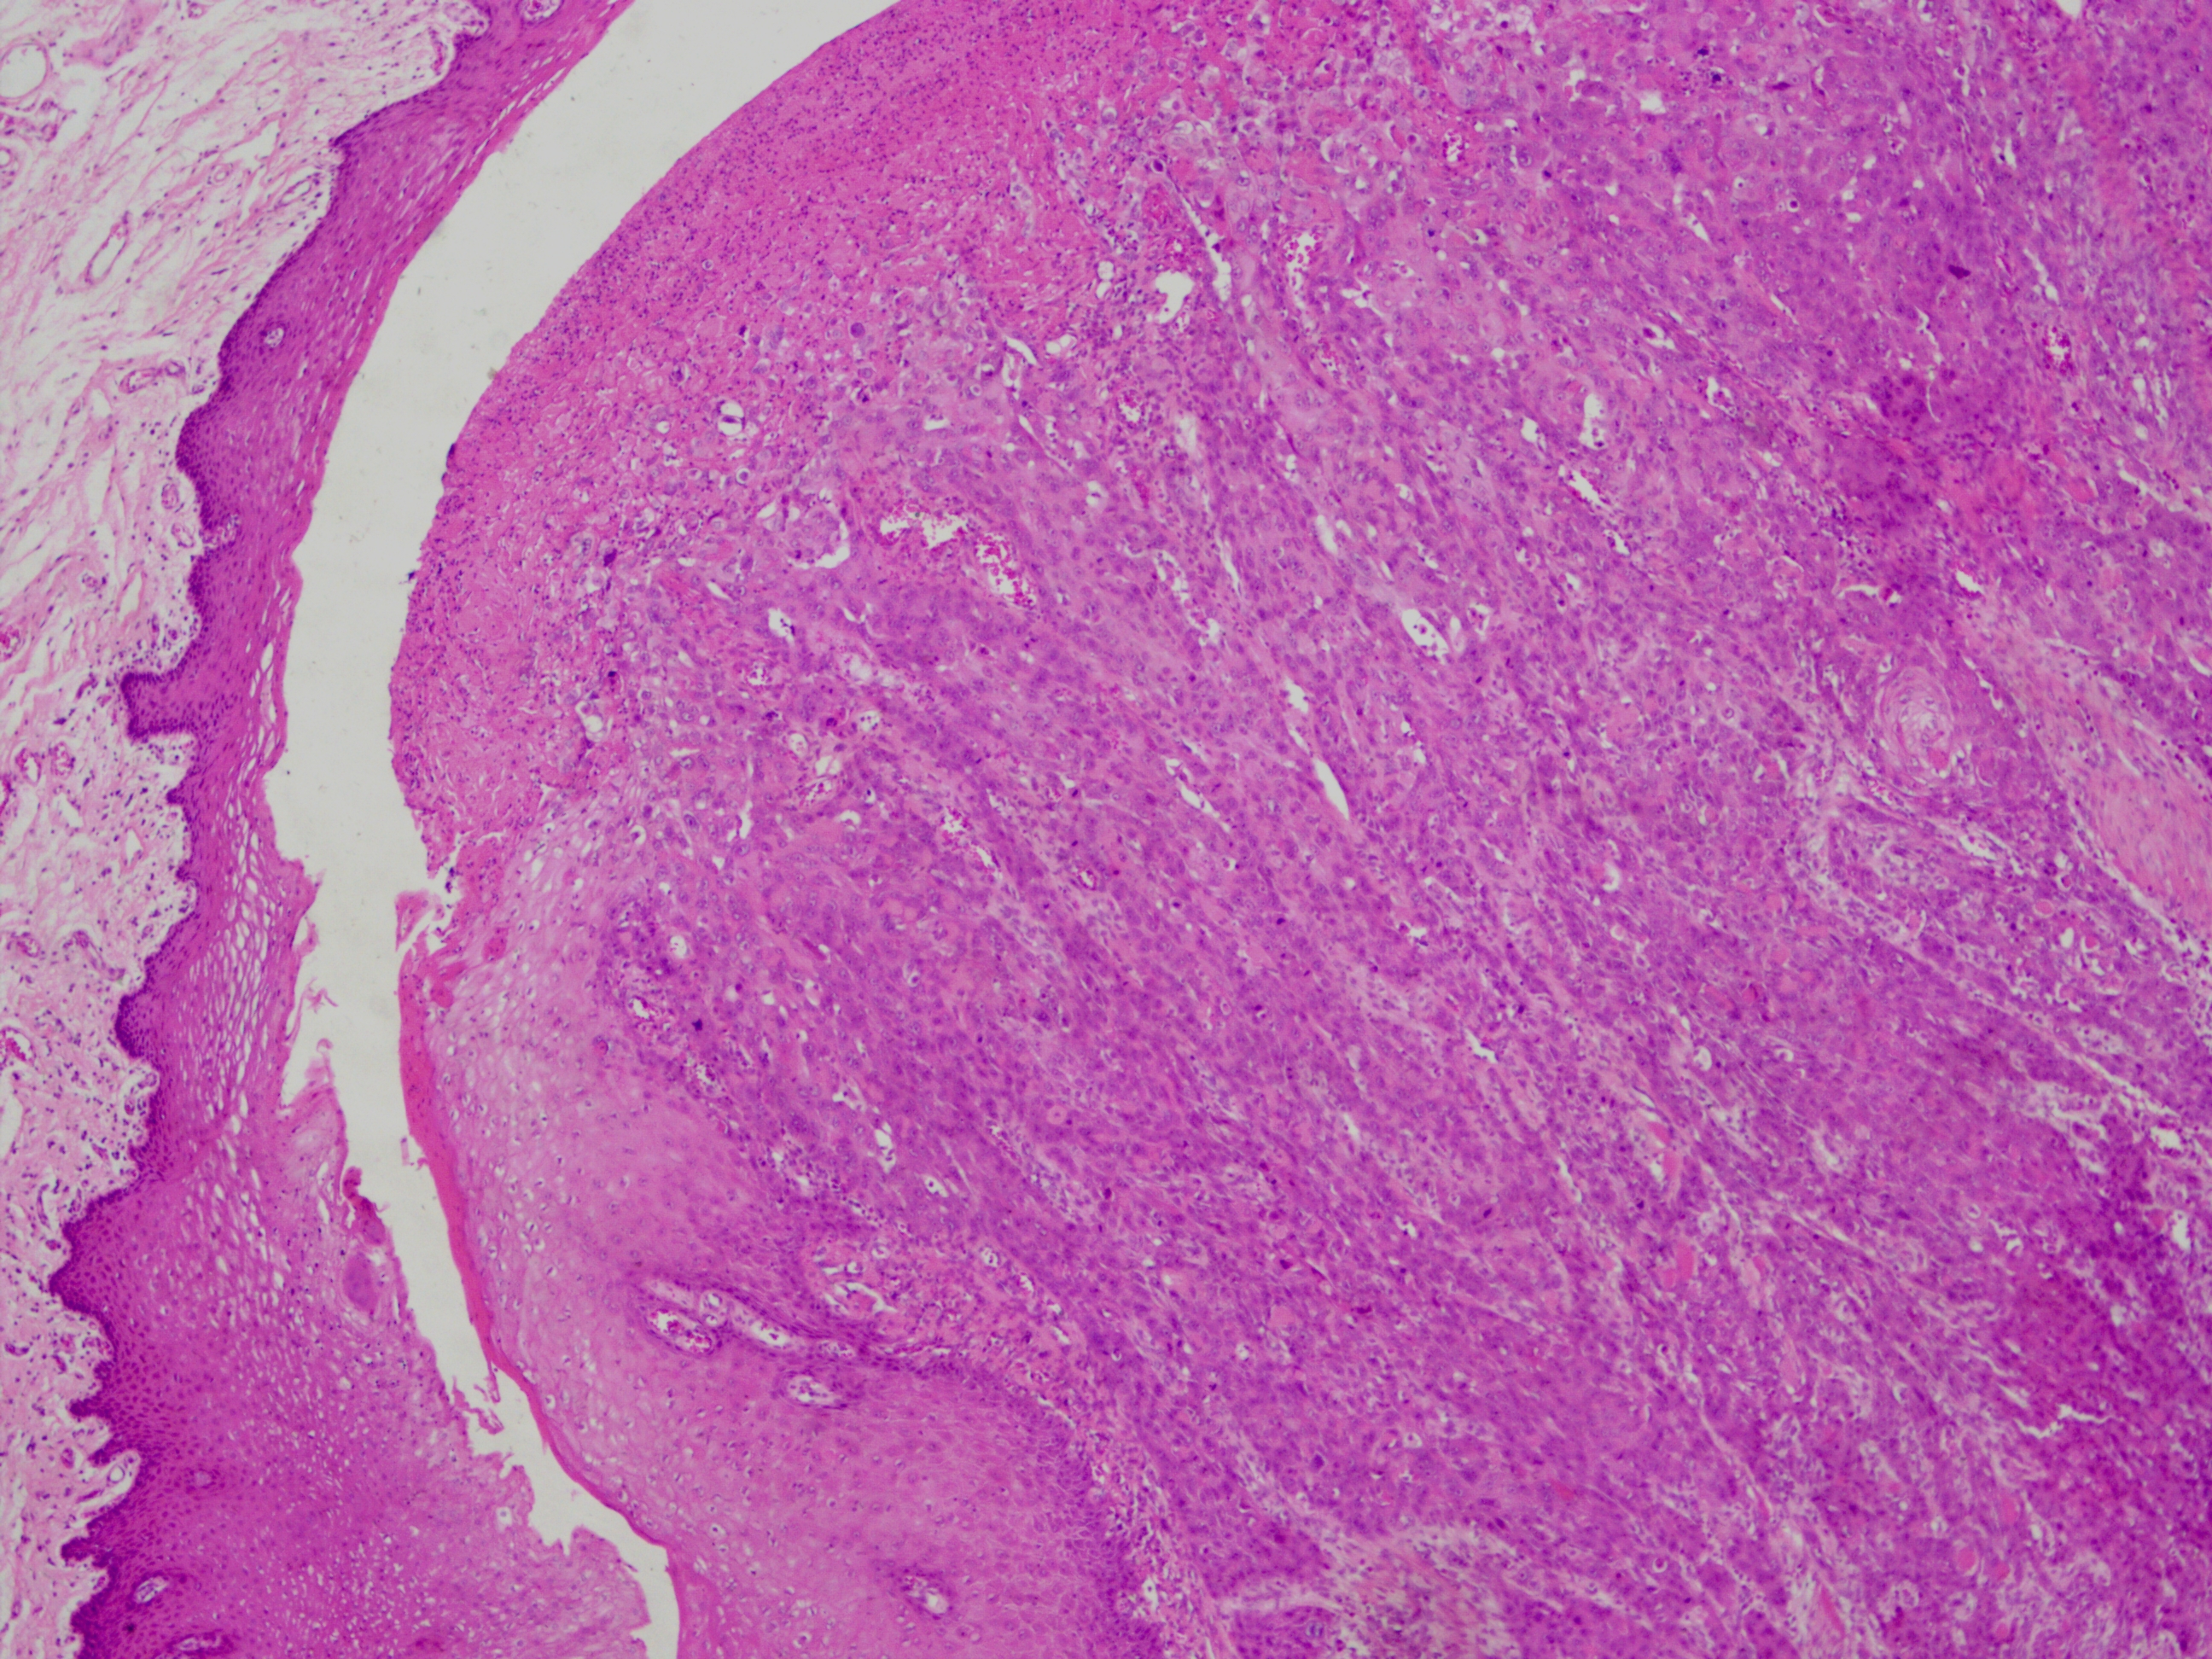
Figure 1. H&E, ×40.
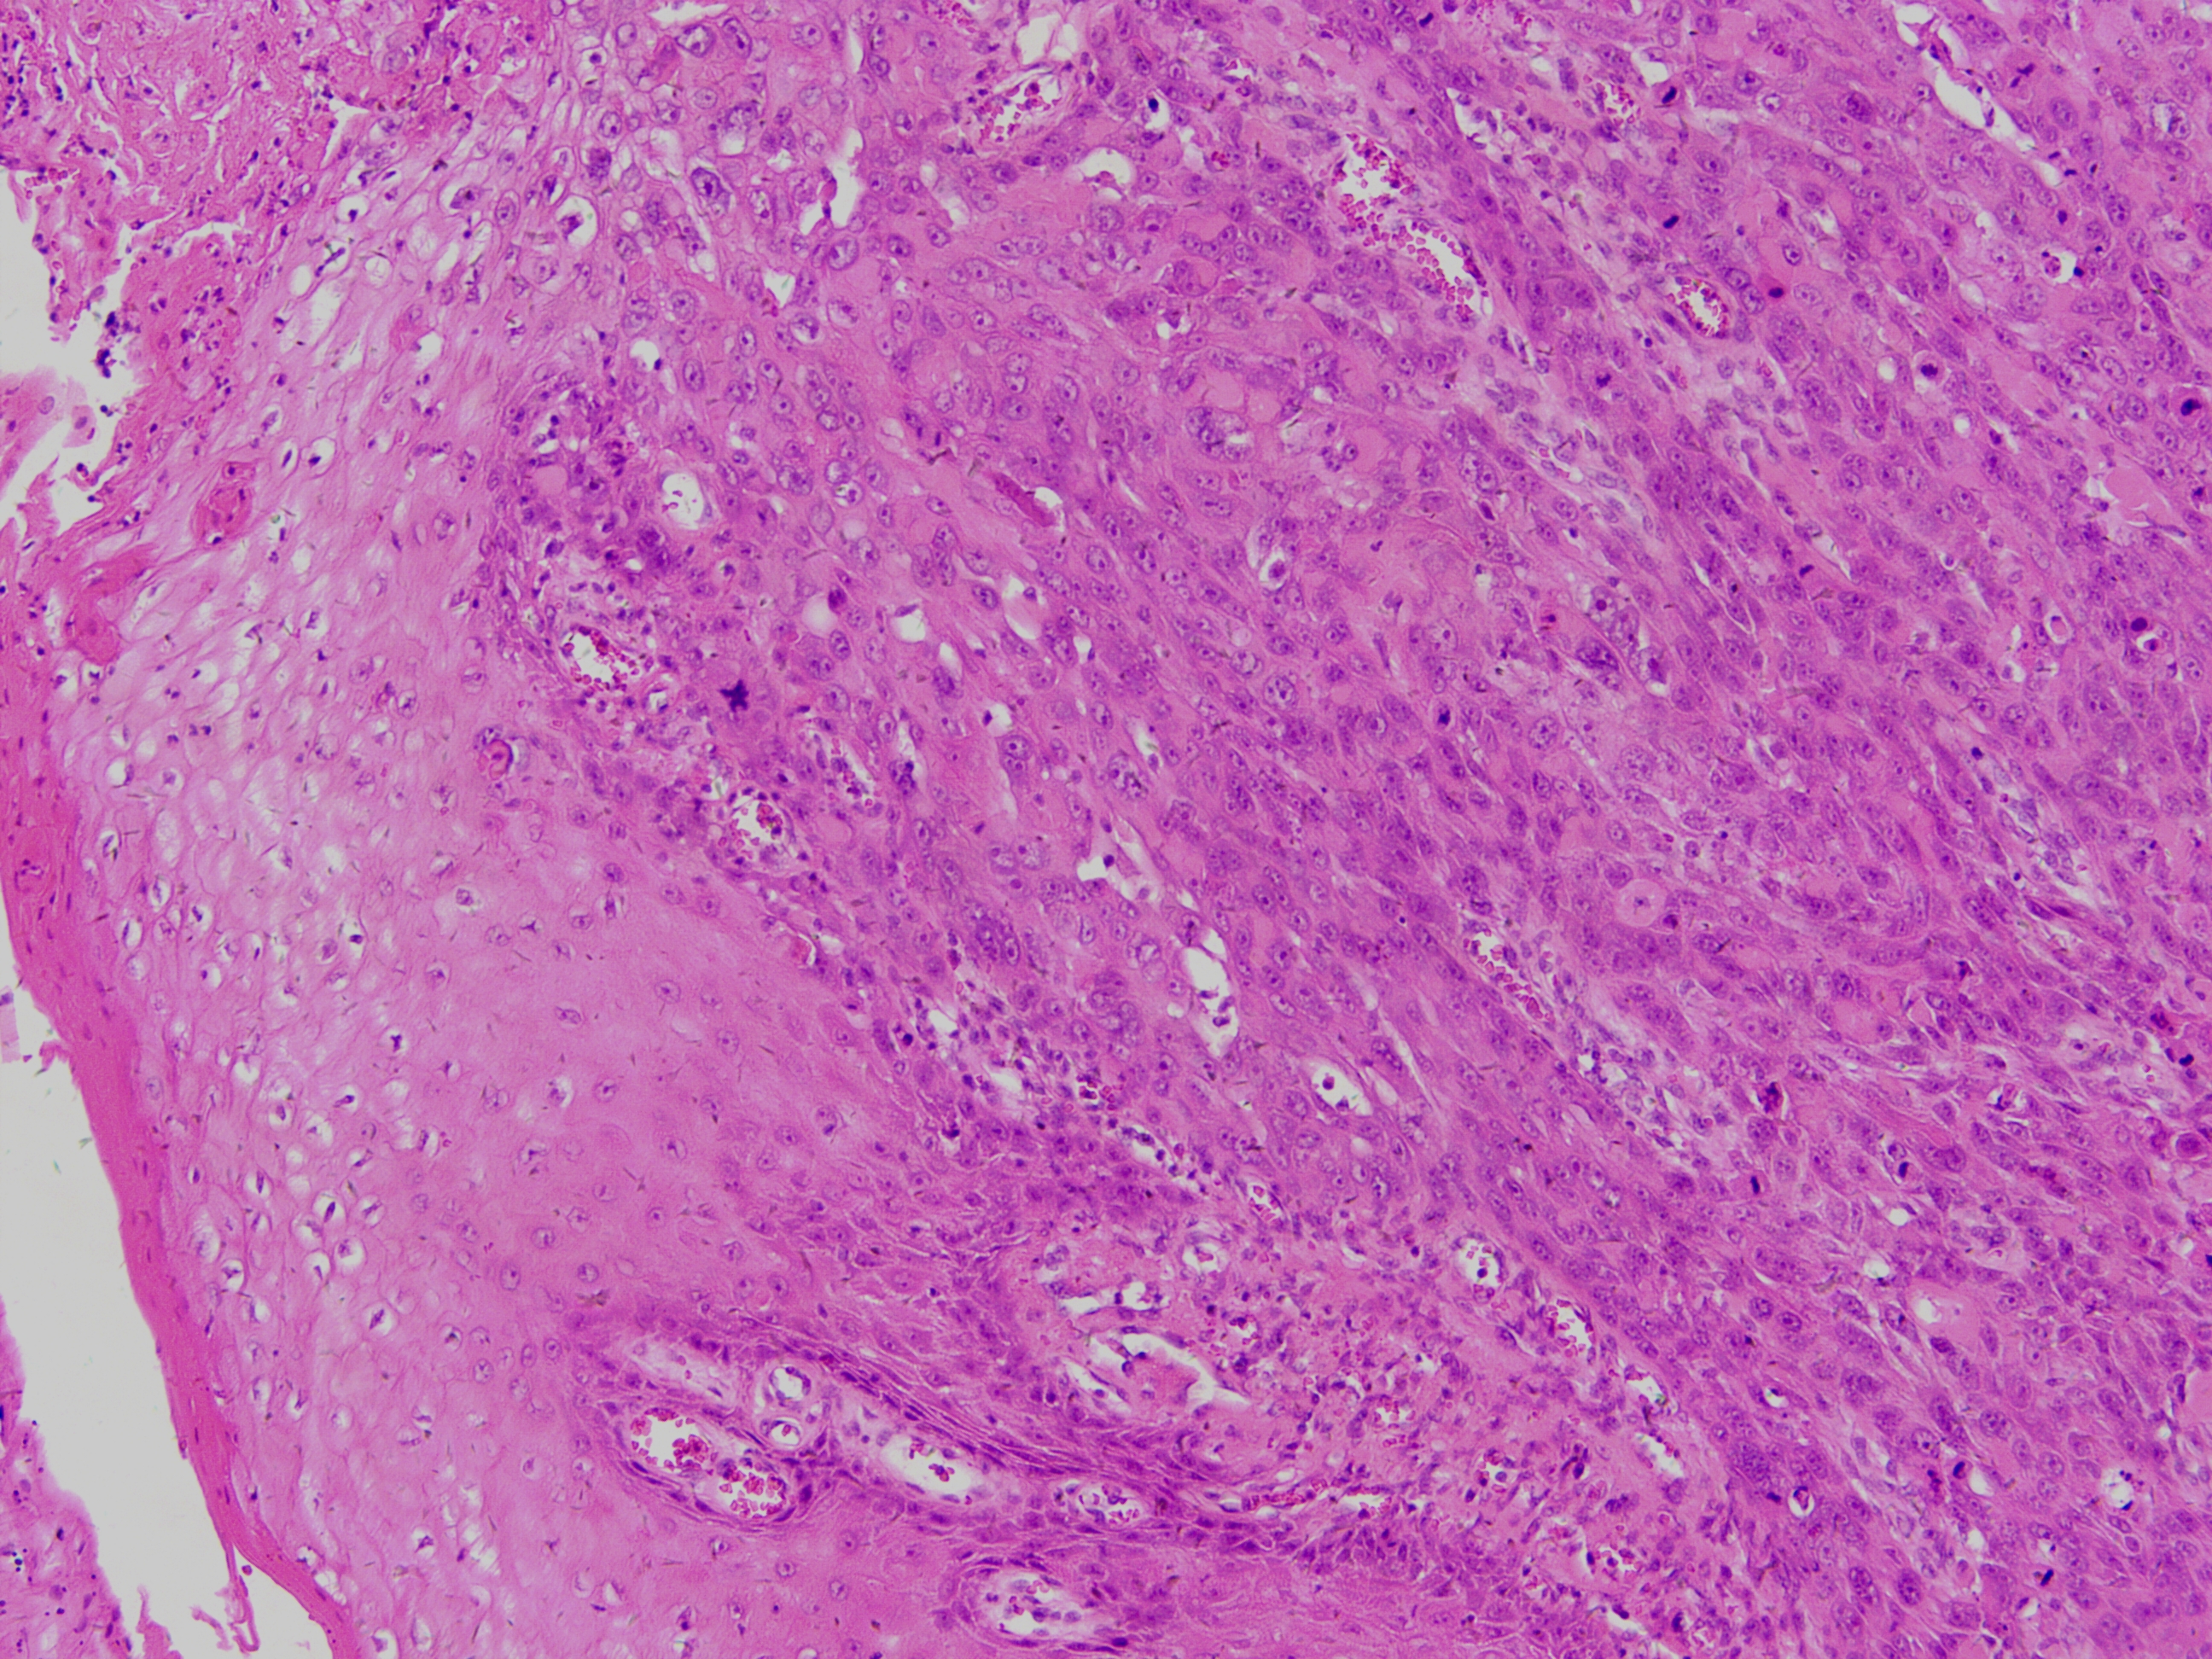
Figure 2. H&E, ×100.
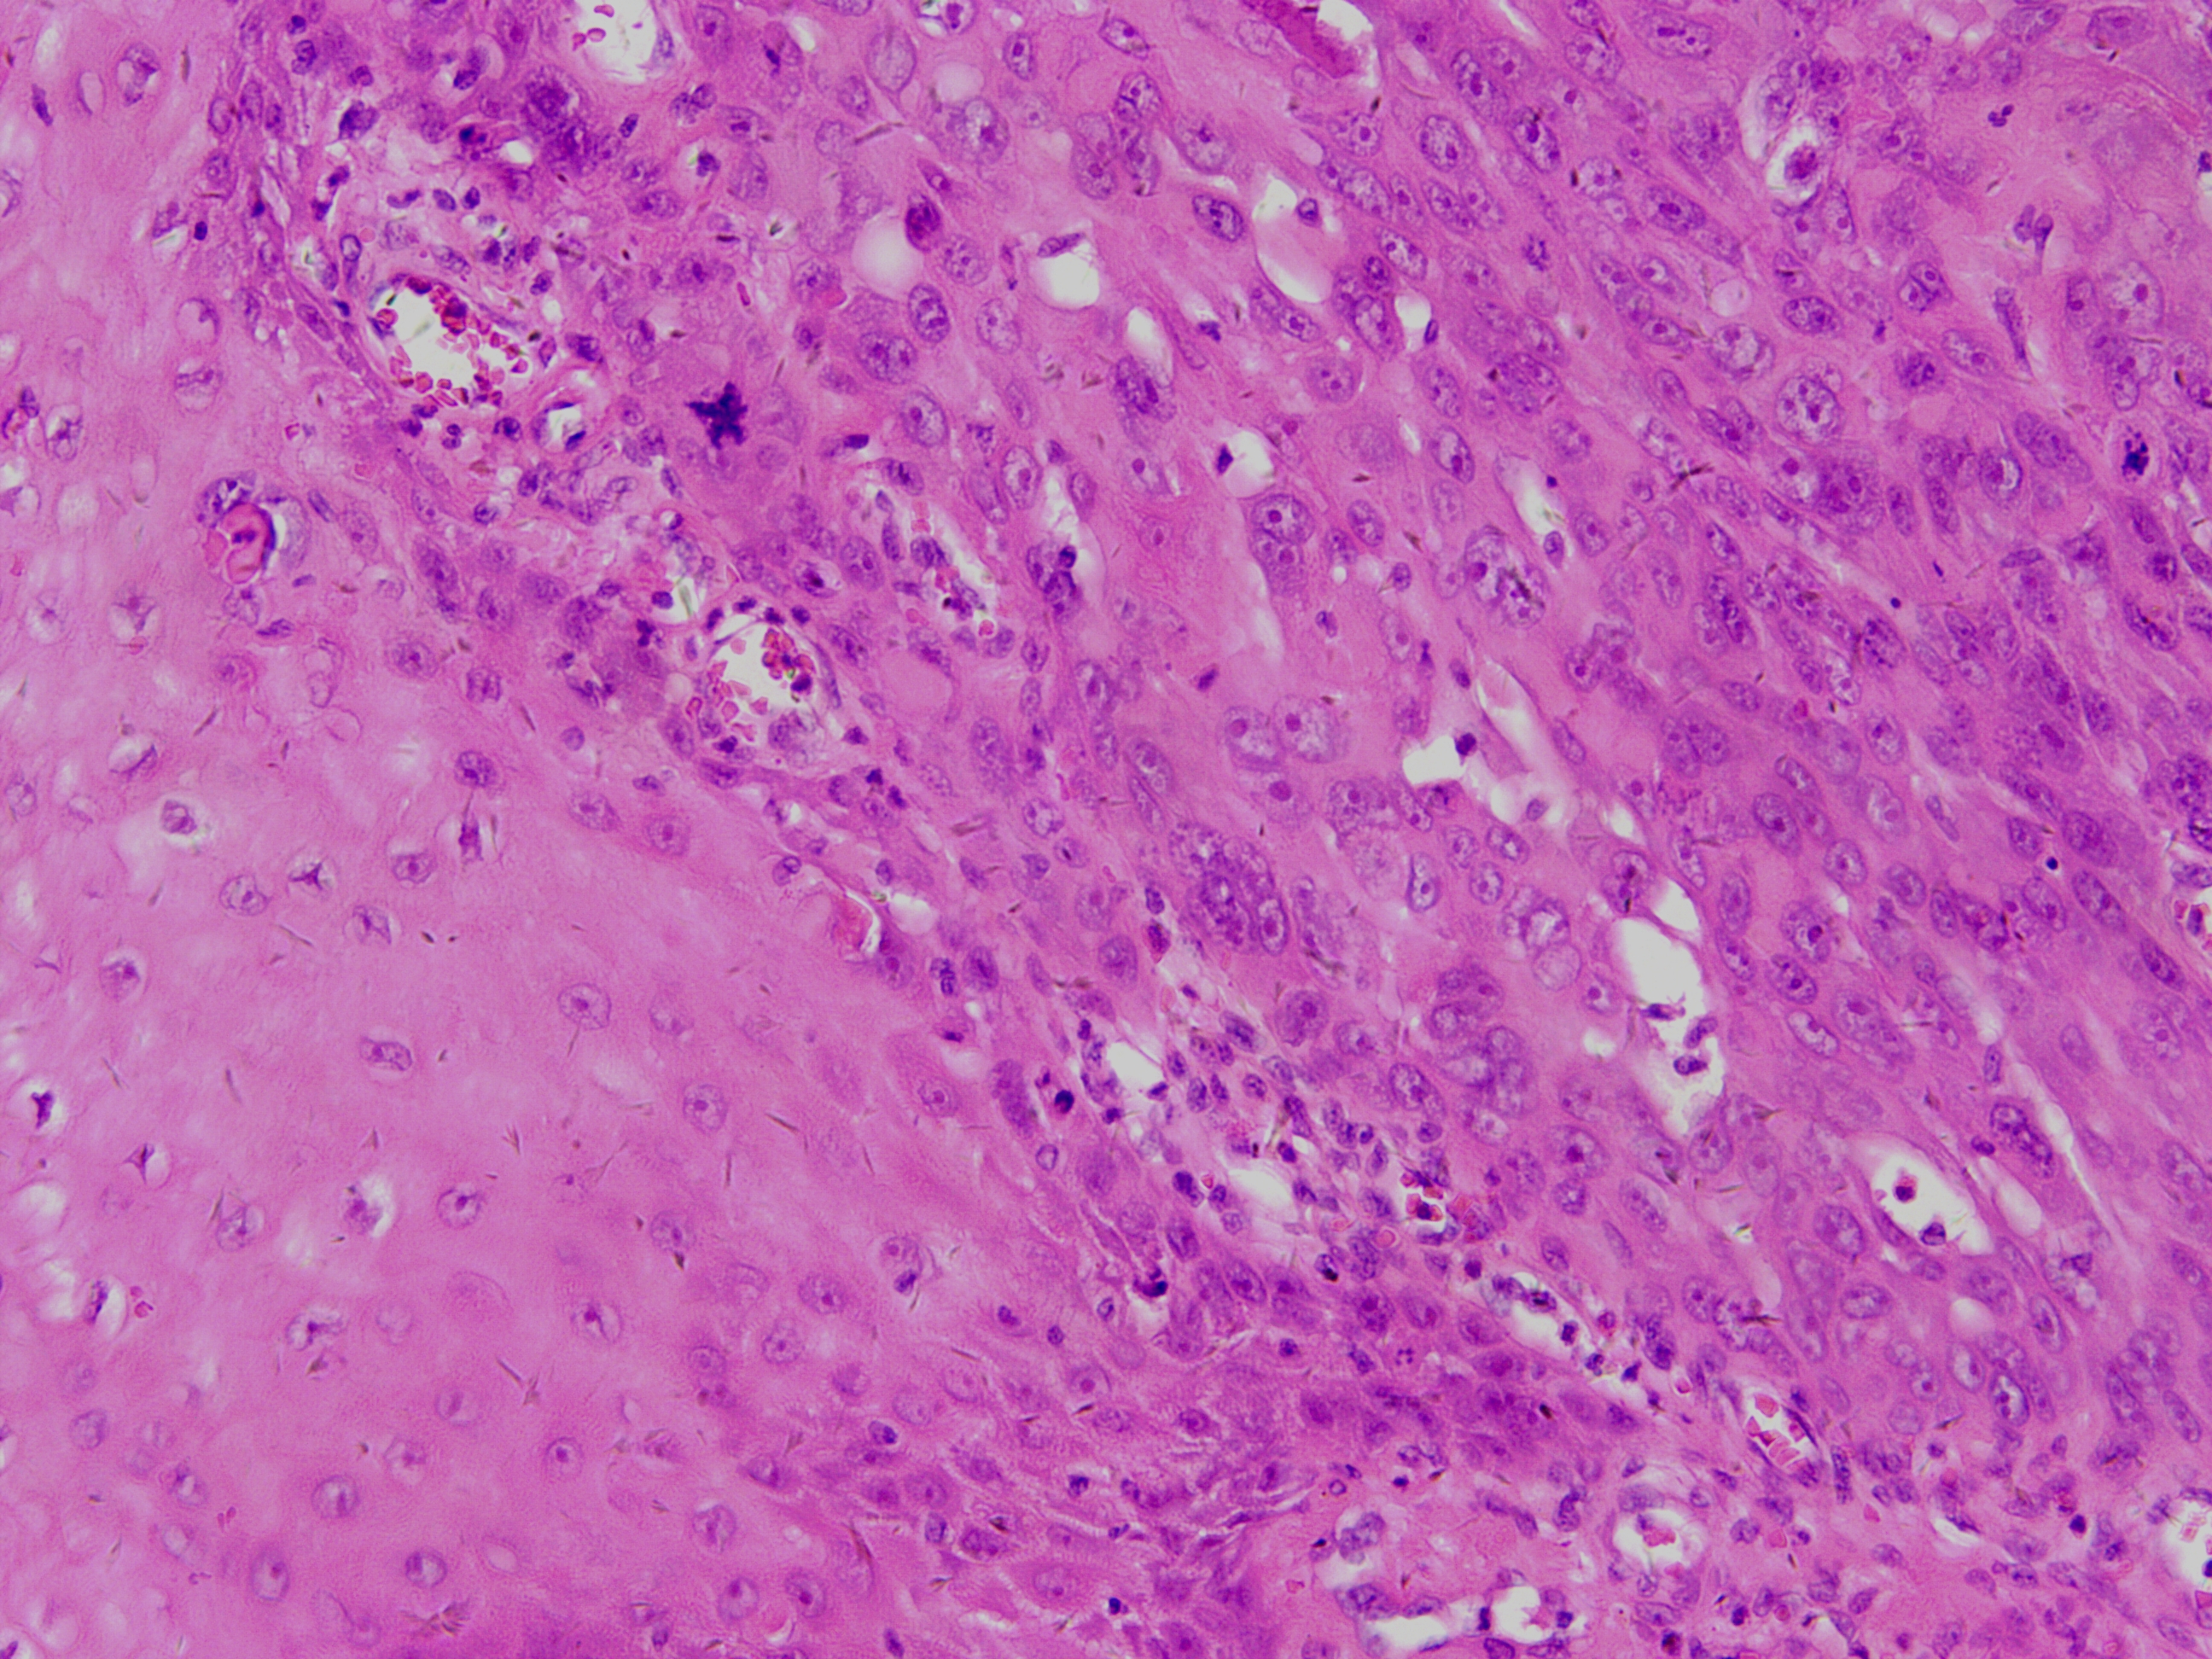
Figure 3. H&E, ×200.
Histology of a lesion of the tongue (H&E). The pathologist photographed the lesion.
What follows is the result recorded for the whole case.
The tumor was diagnosed as moderately differentiated squamous cell carcinoma (G2).